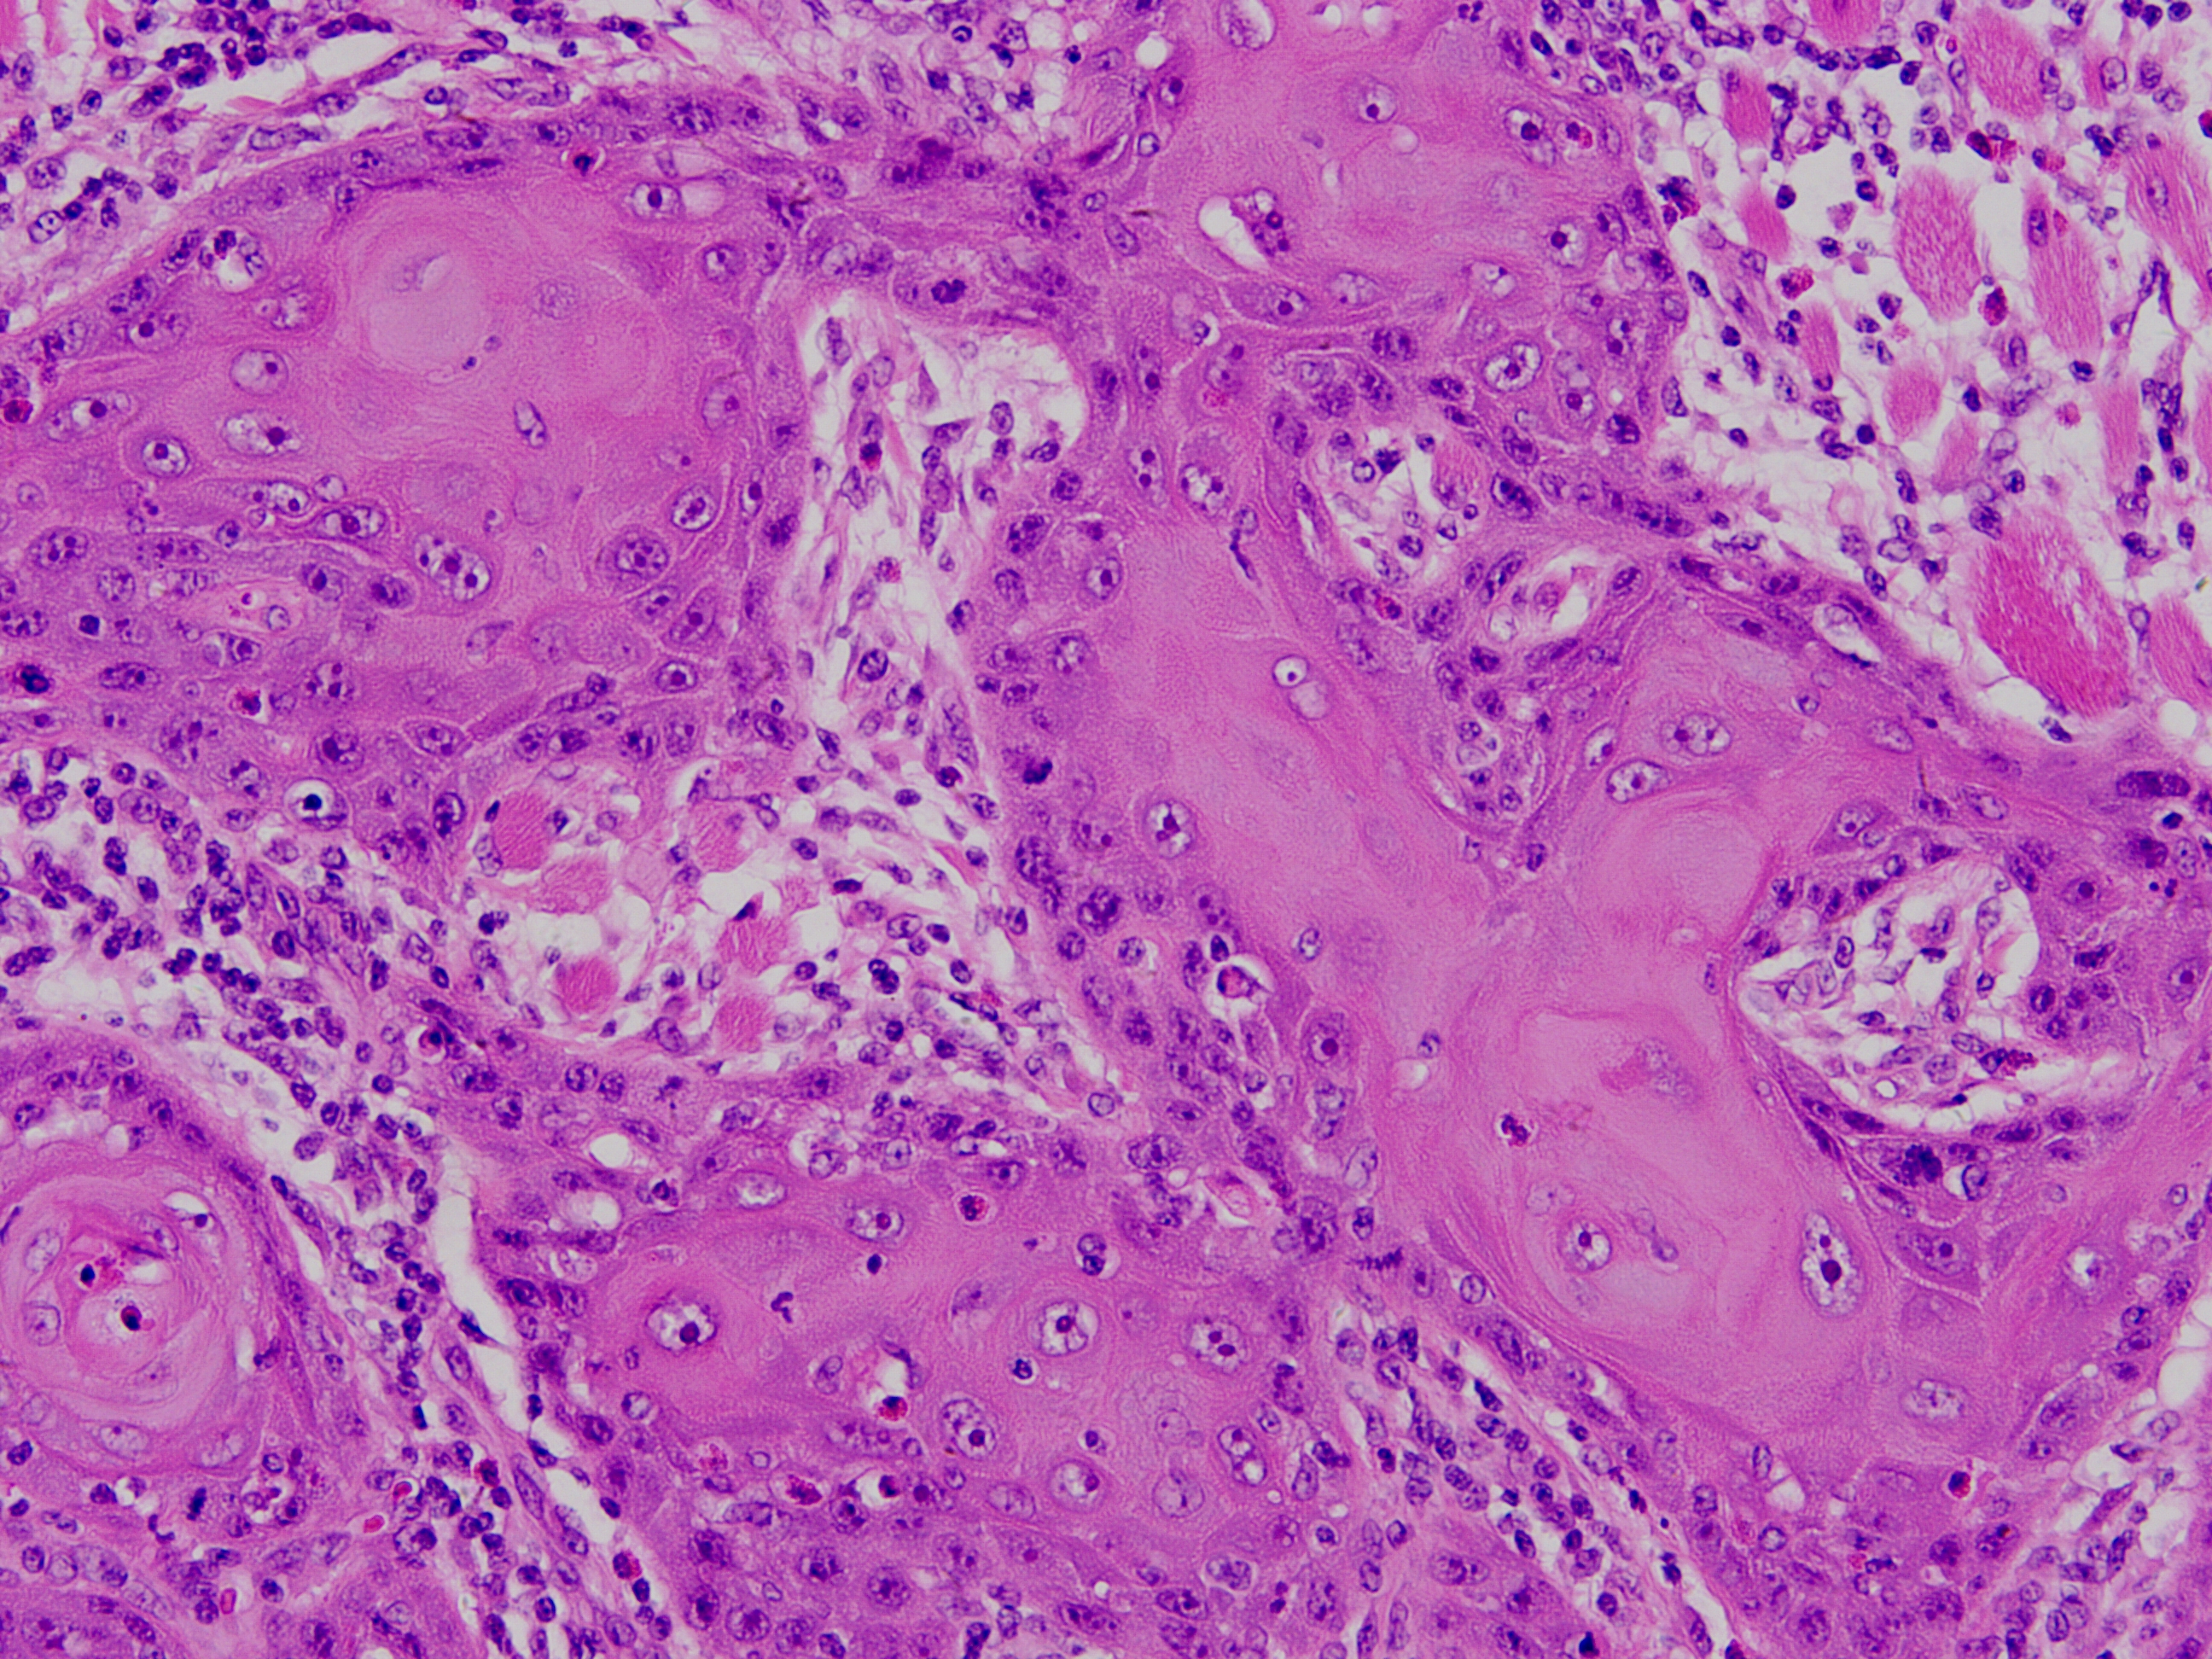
View 1: total magnification 200×.
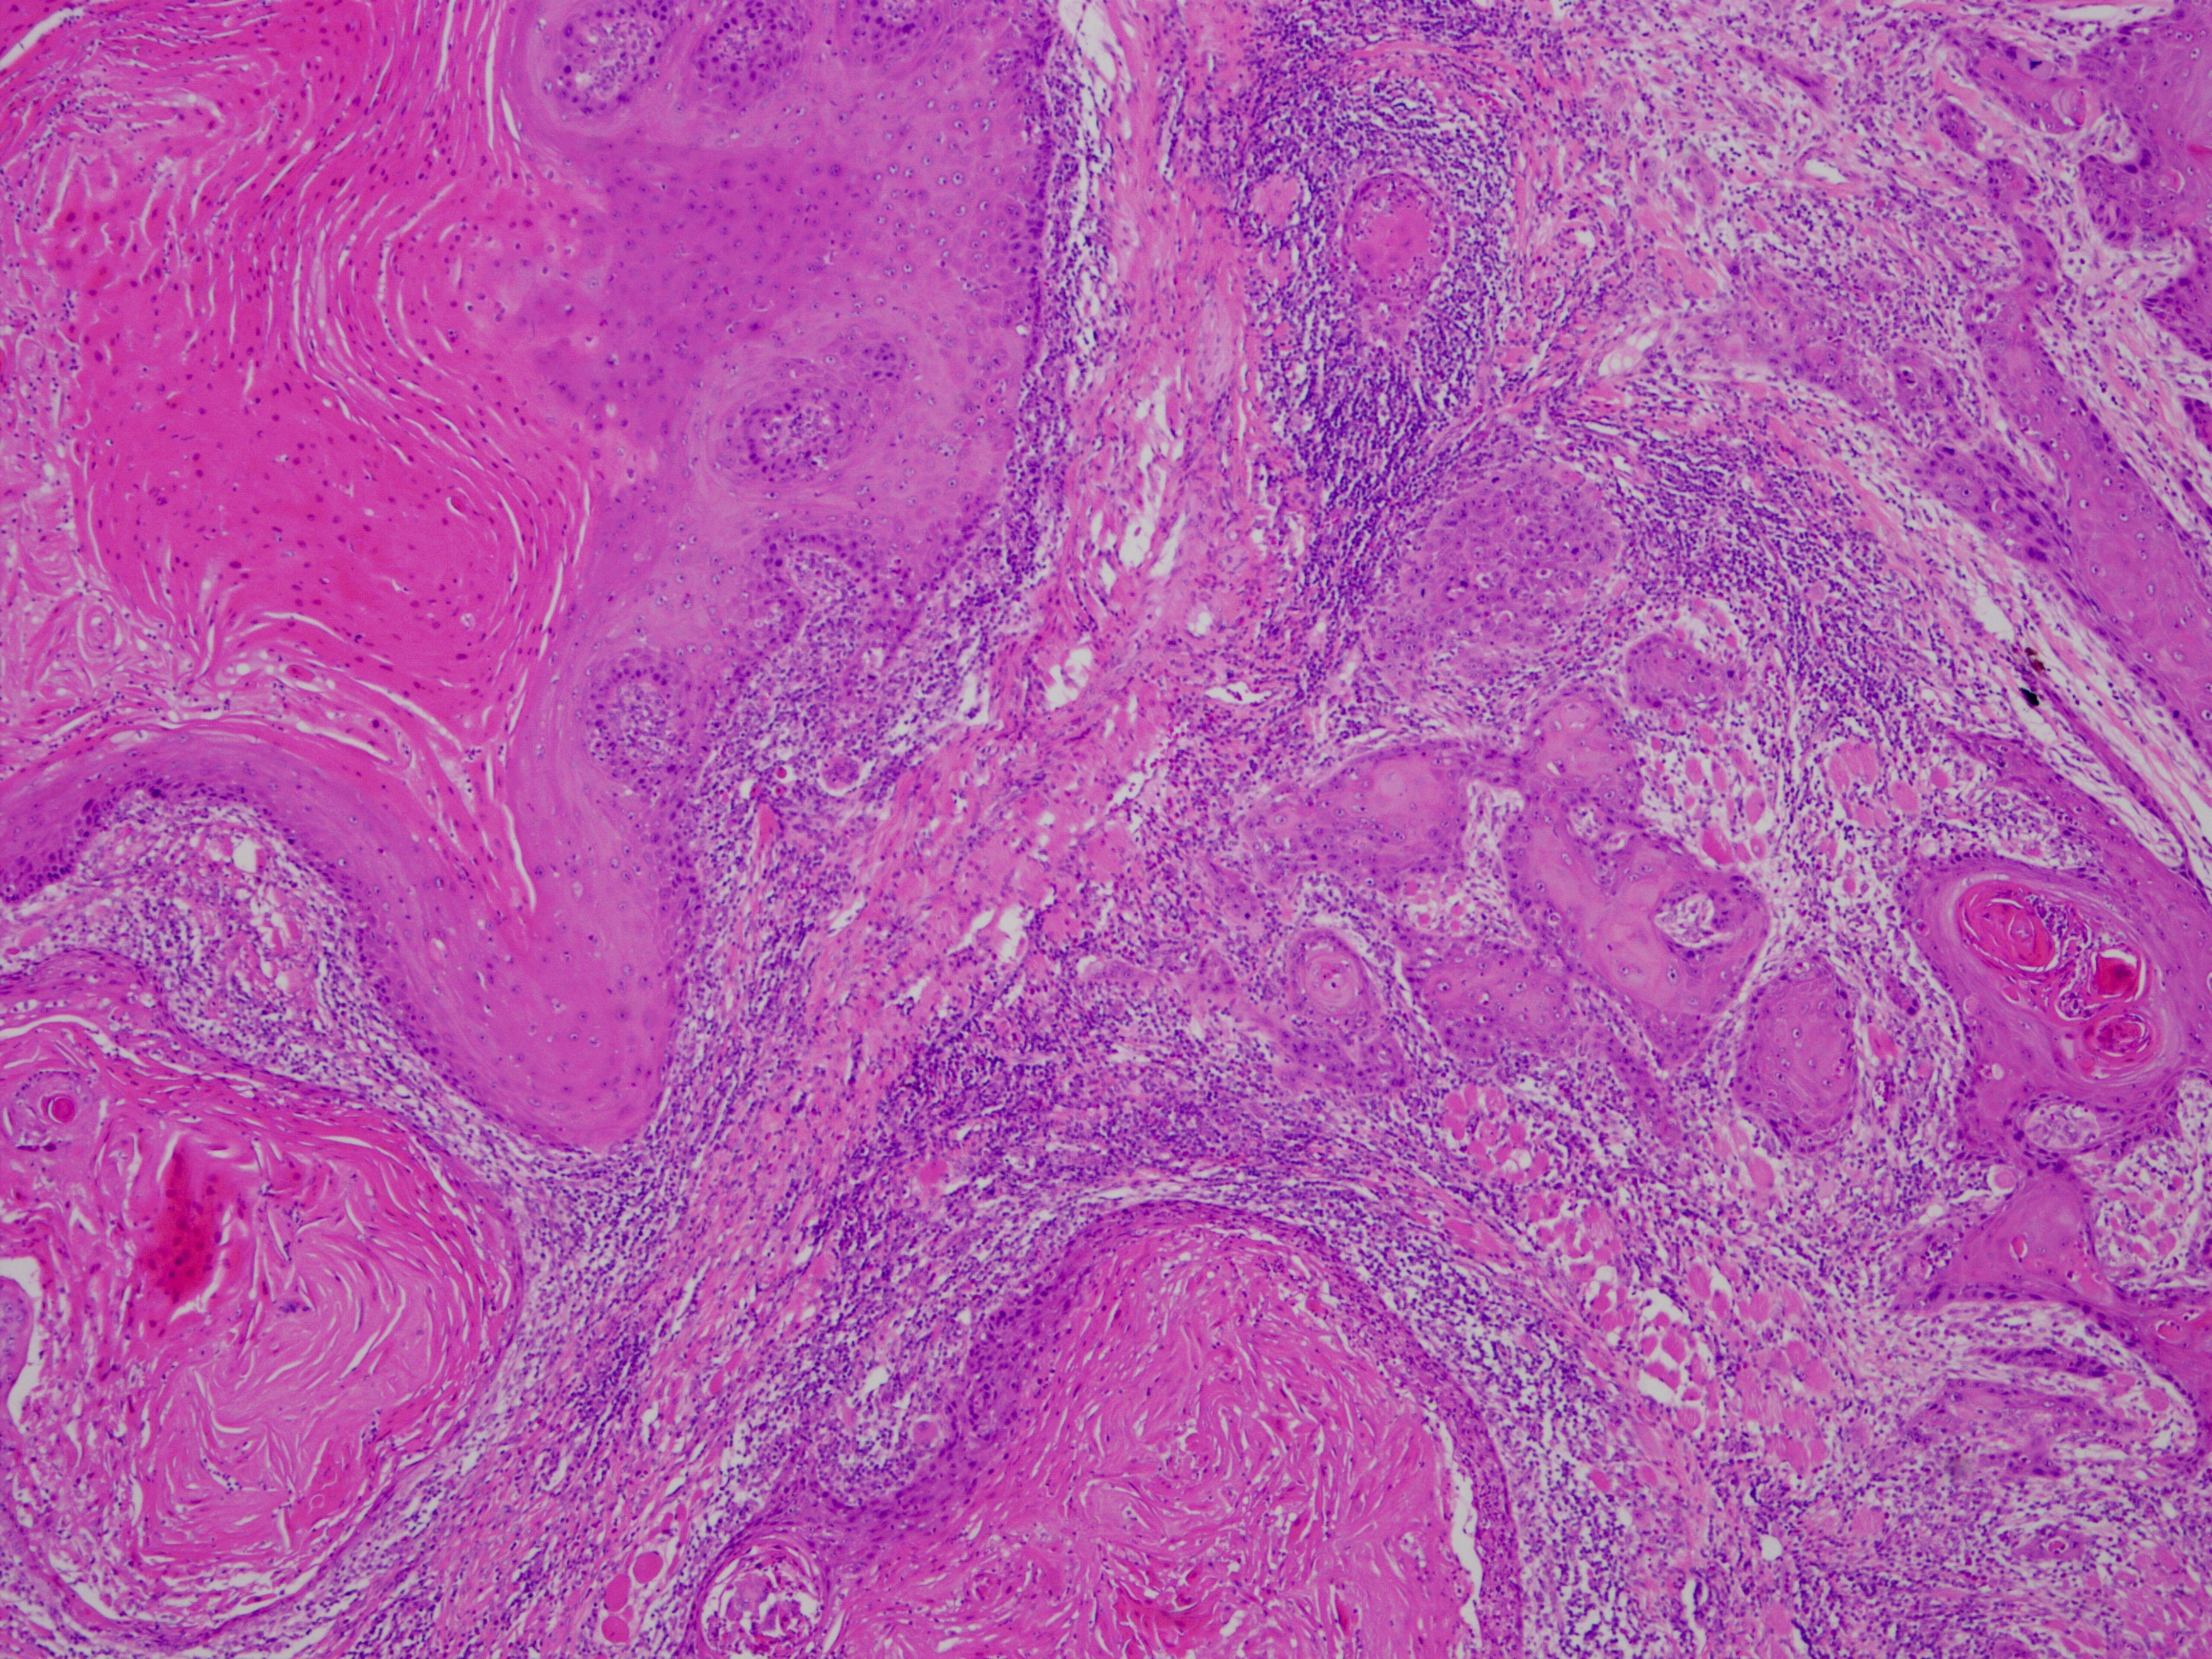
View 2: total magnification 40×.
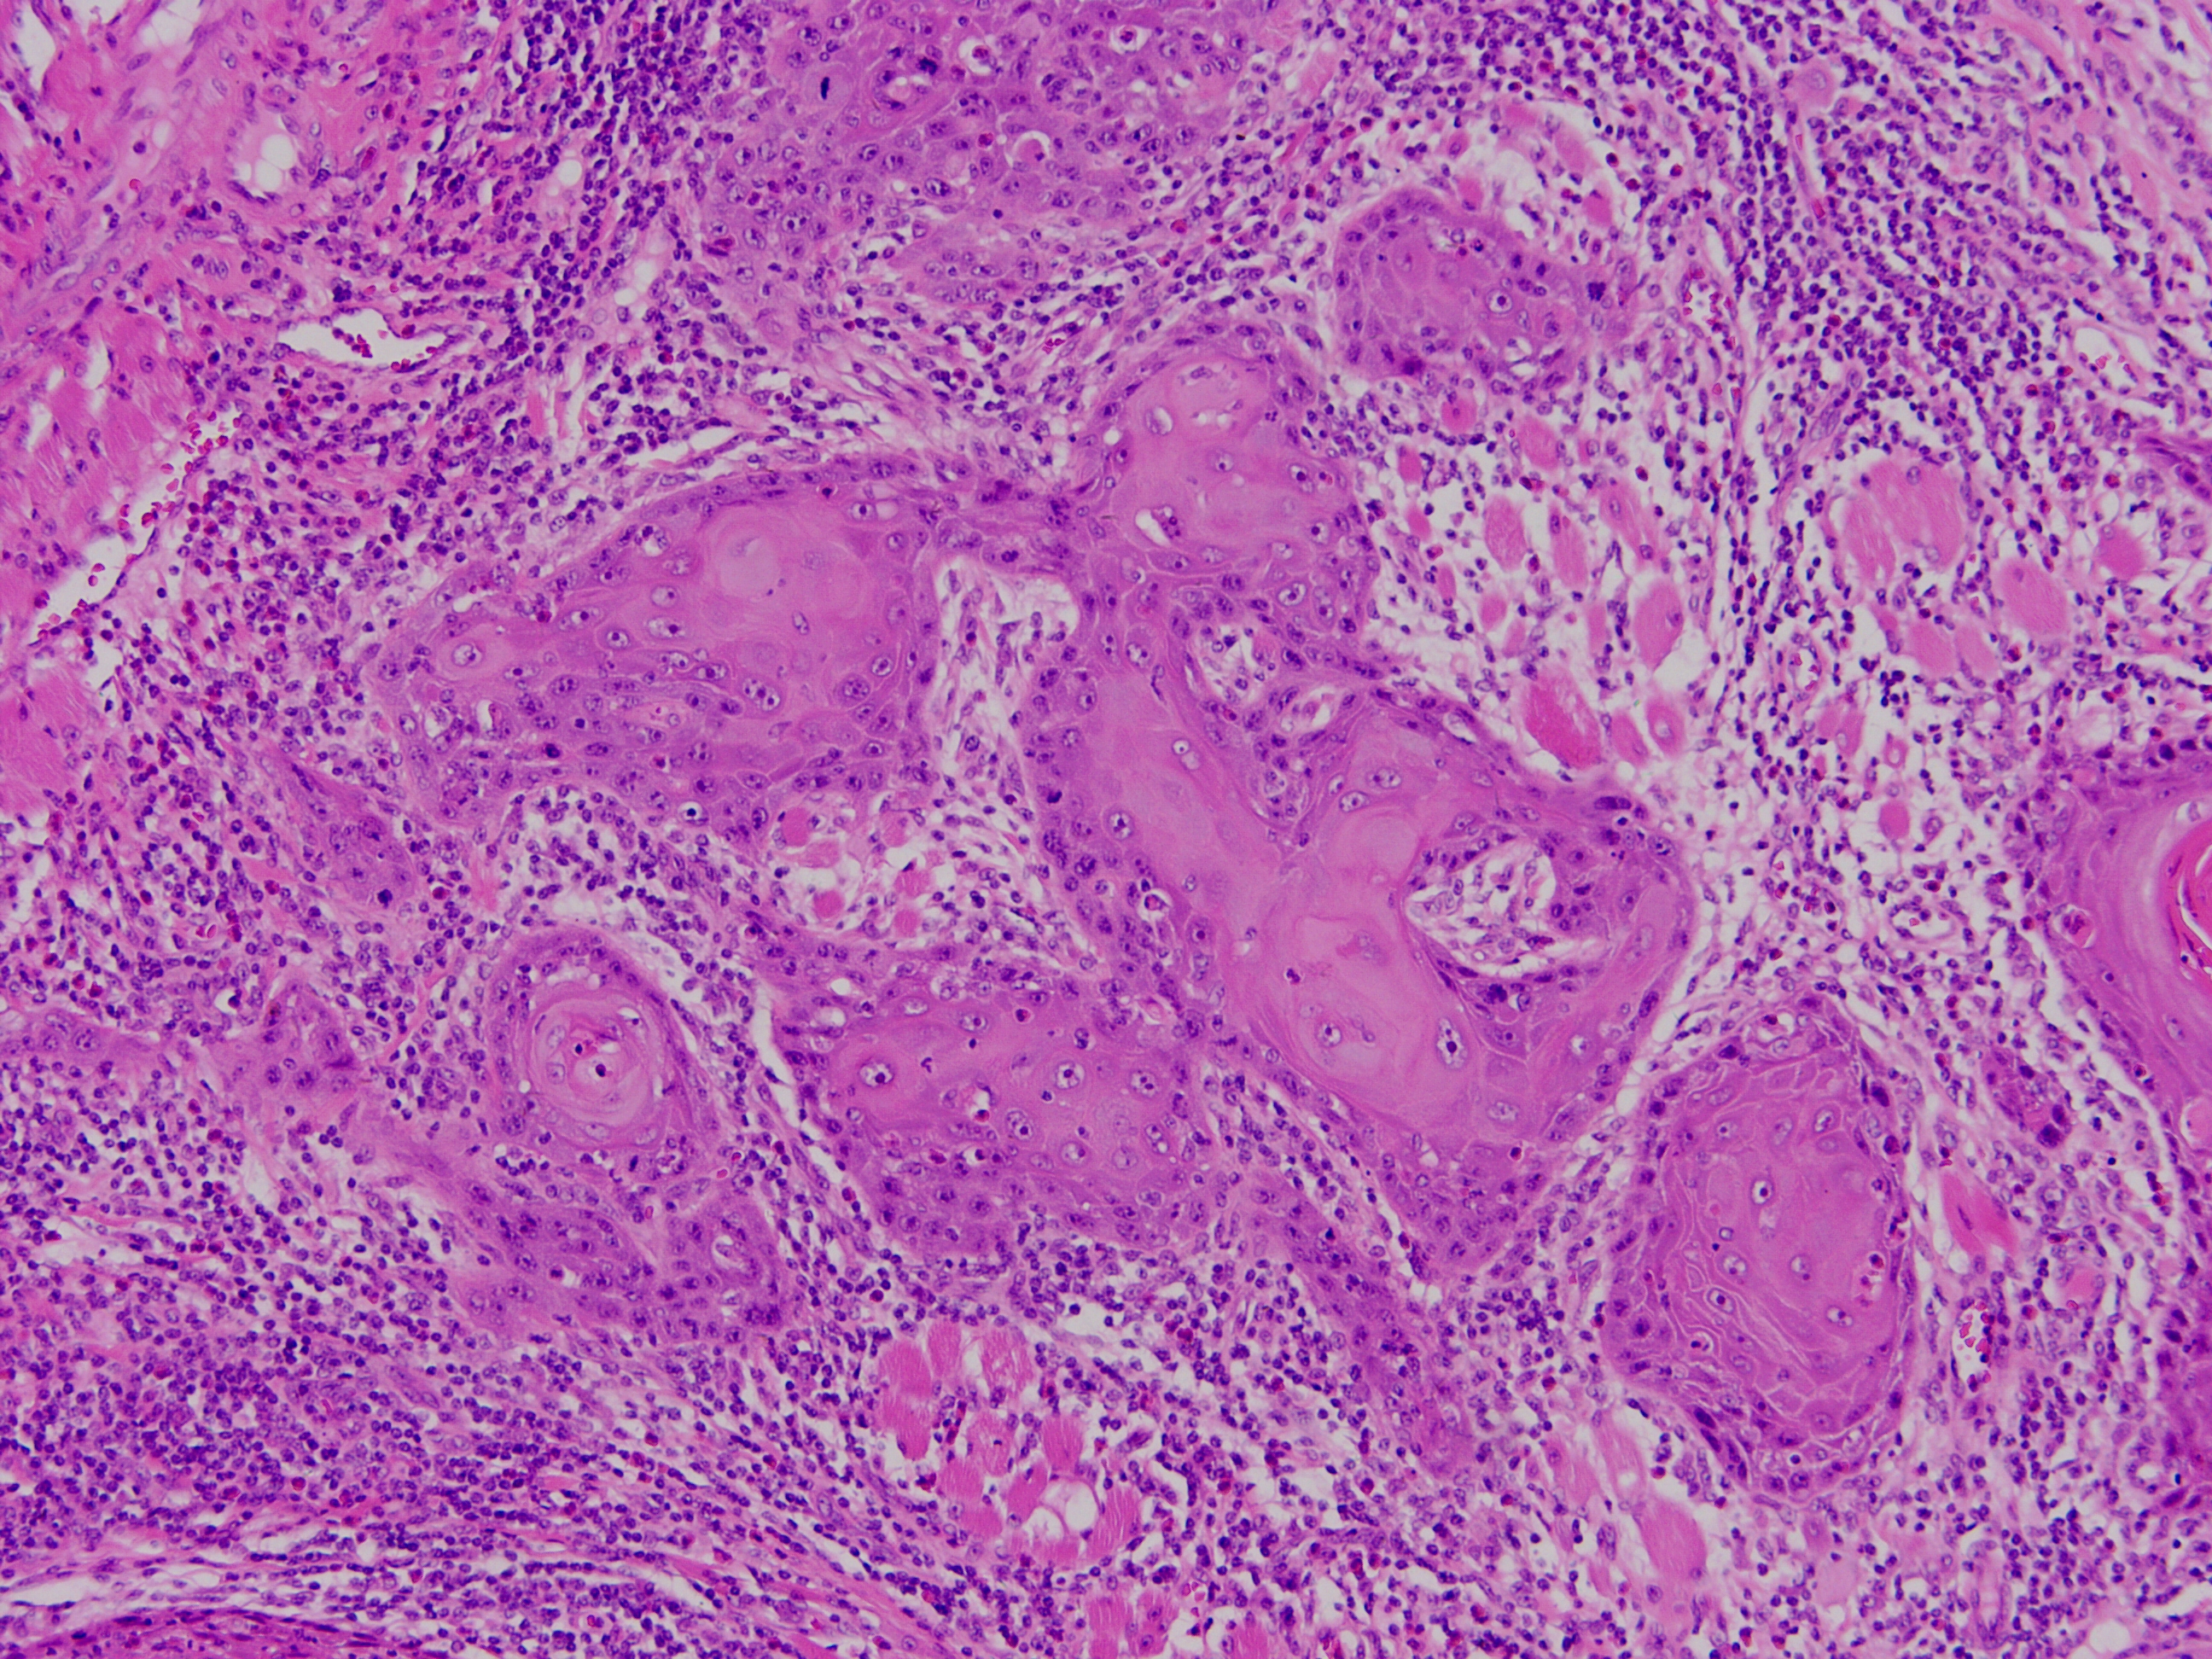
View 3: total magnification 100×.
Formalin-fixed, paraffin-embedded tissue from the tongue, stained with H&E; three views of one area from the center of the lesion.
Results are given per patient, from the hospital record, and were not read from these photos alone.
{
  "diagnosis": "oral squamous cell carcinoma",
  "differentiation": "well differentiated",
  "recorded_in_chart": {
    "perineural_invasion": false,
    "vascular_invasion": false,
    "lymph_node_metastasis": false,
    "surgical_margin": "clear of tumor"
  }
}